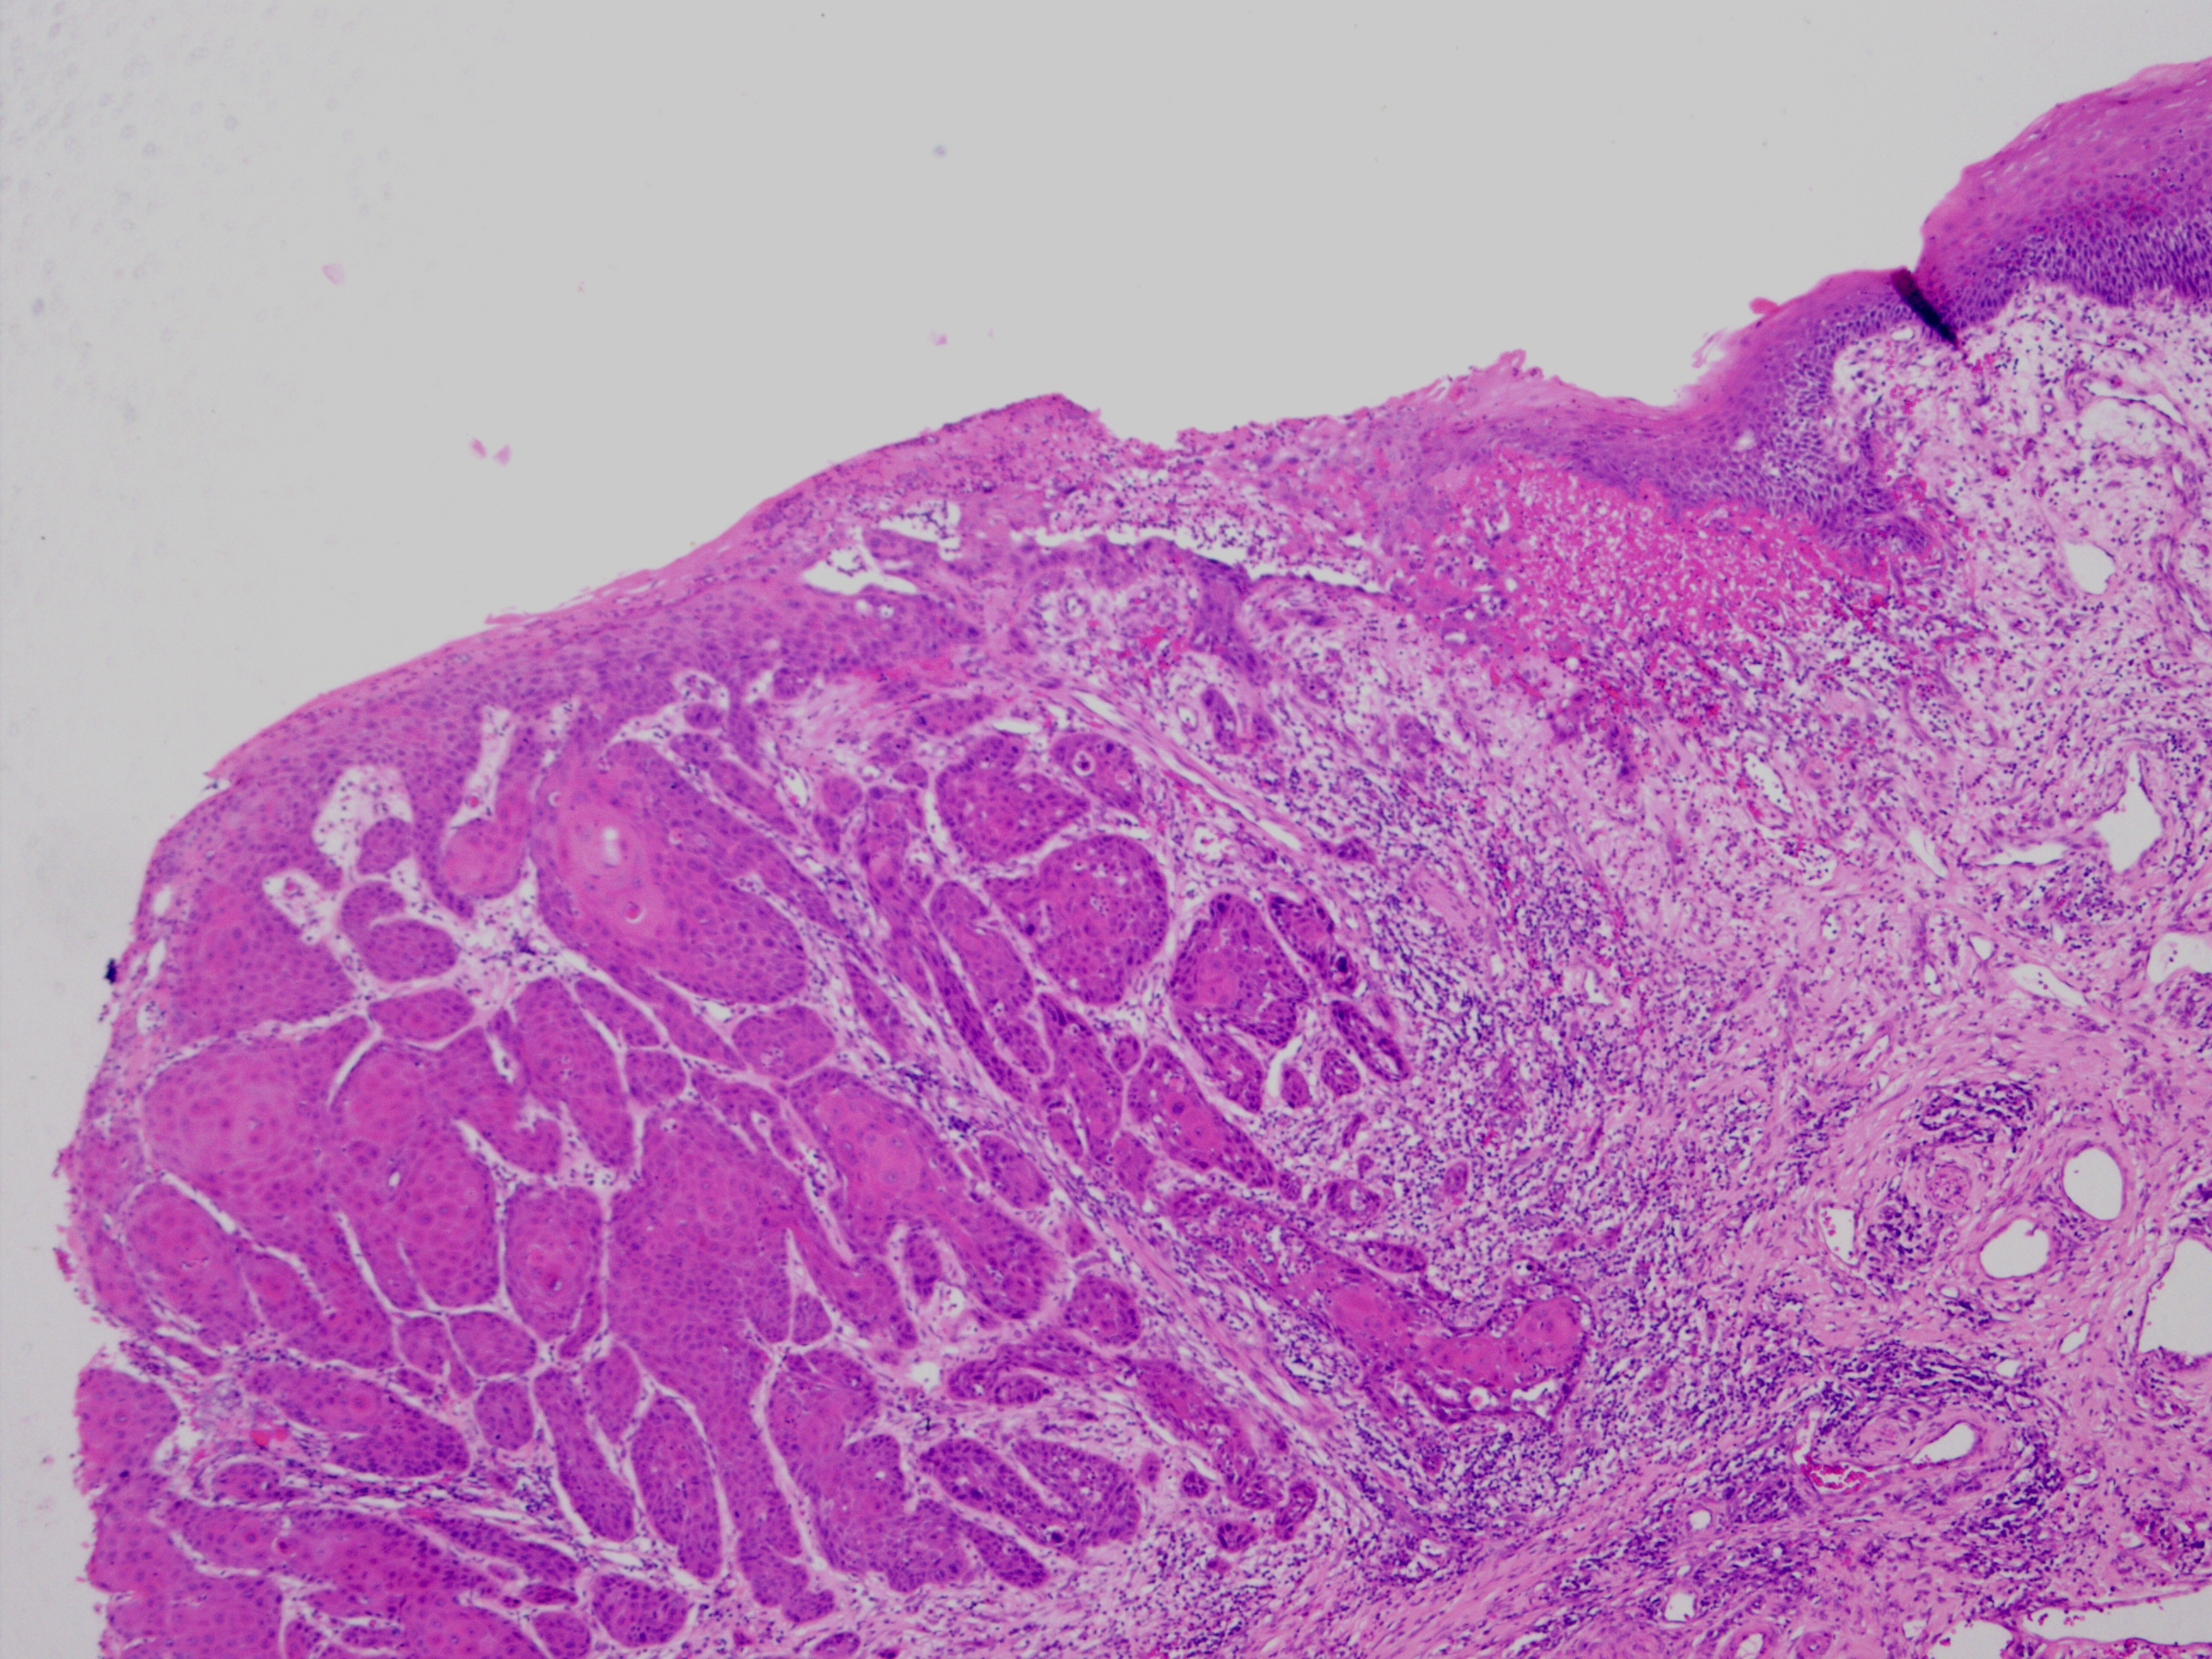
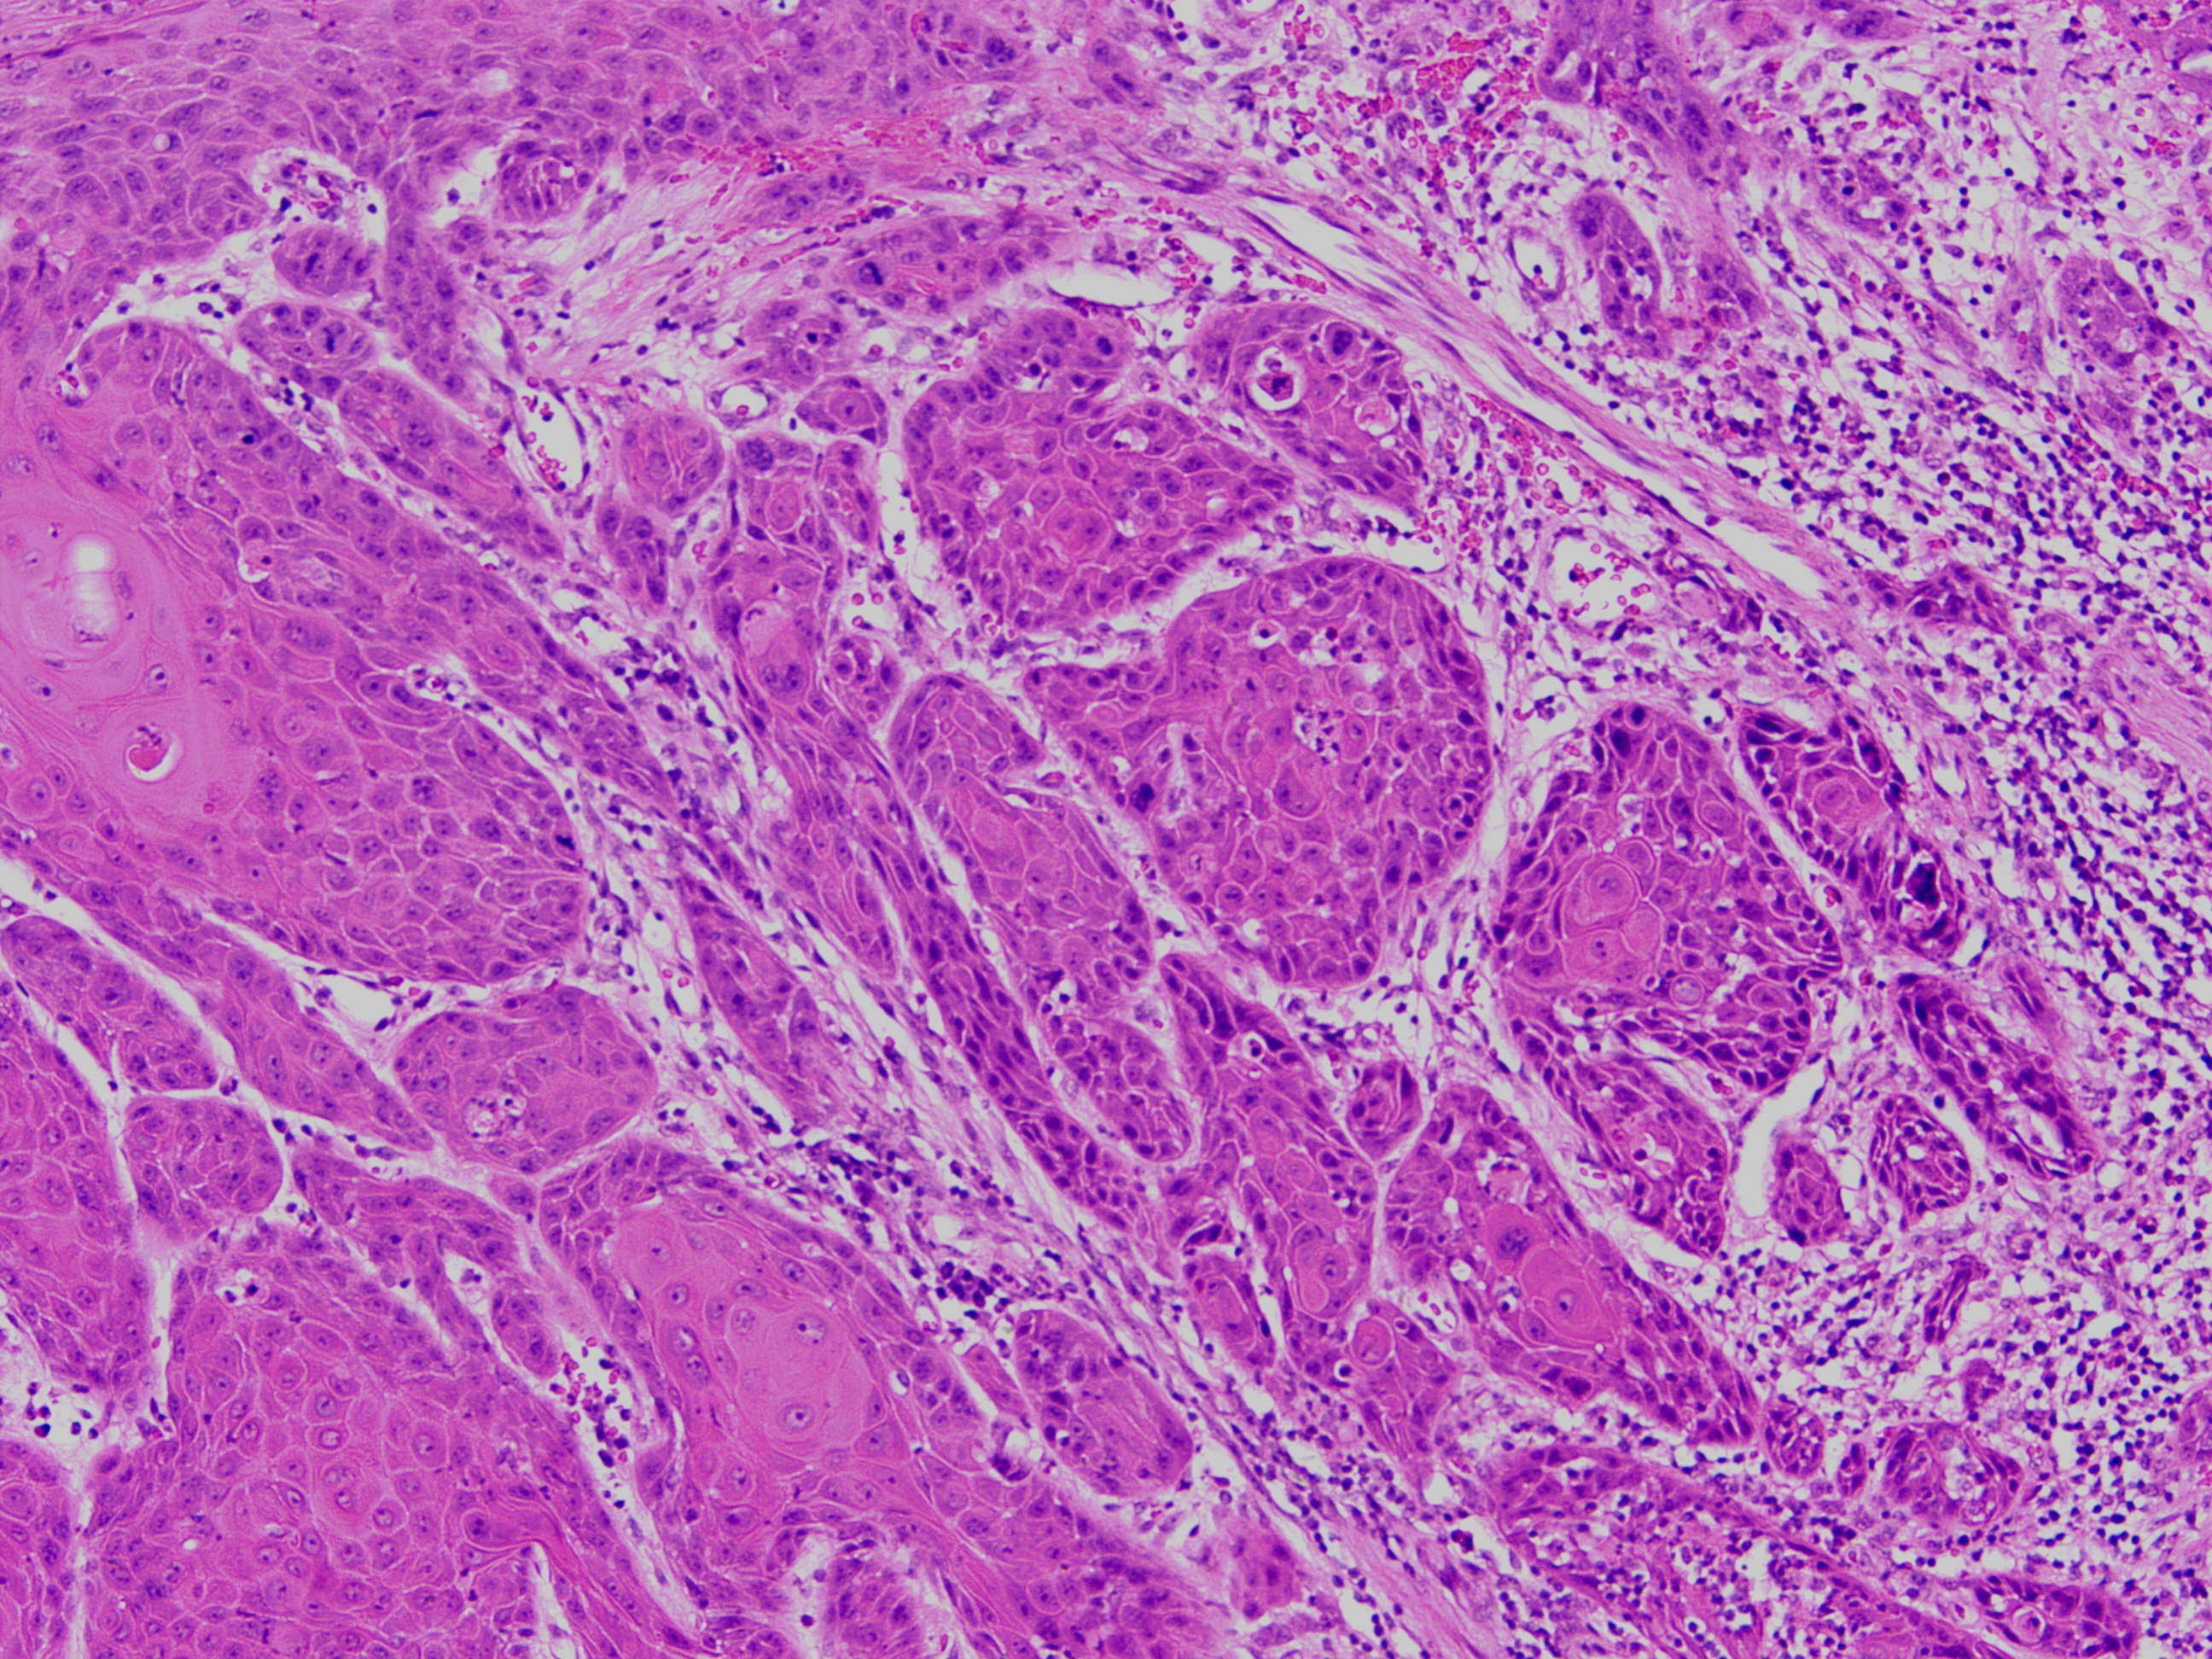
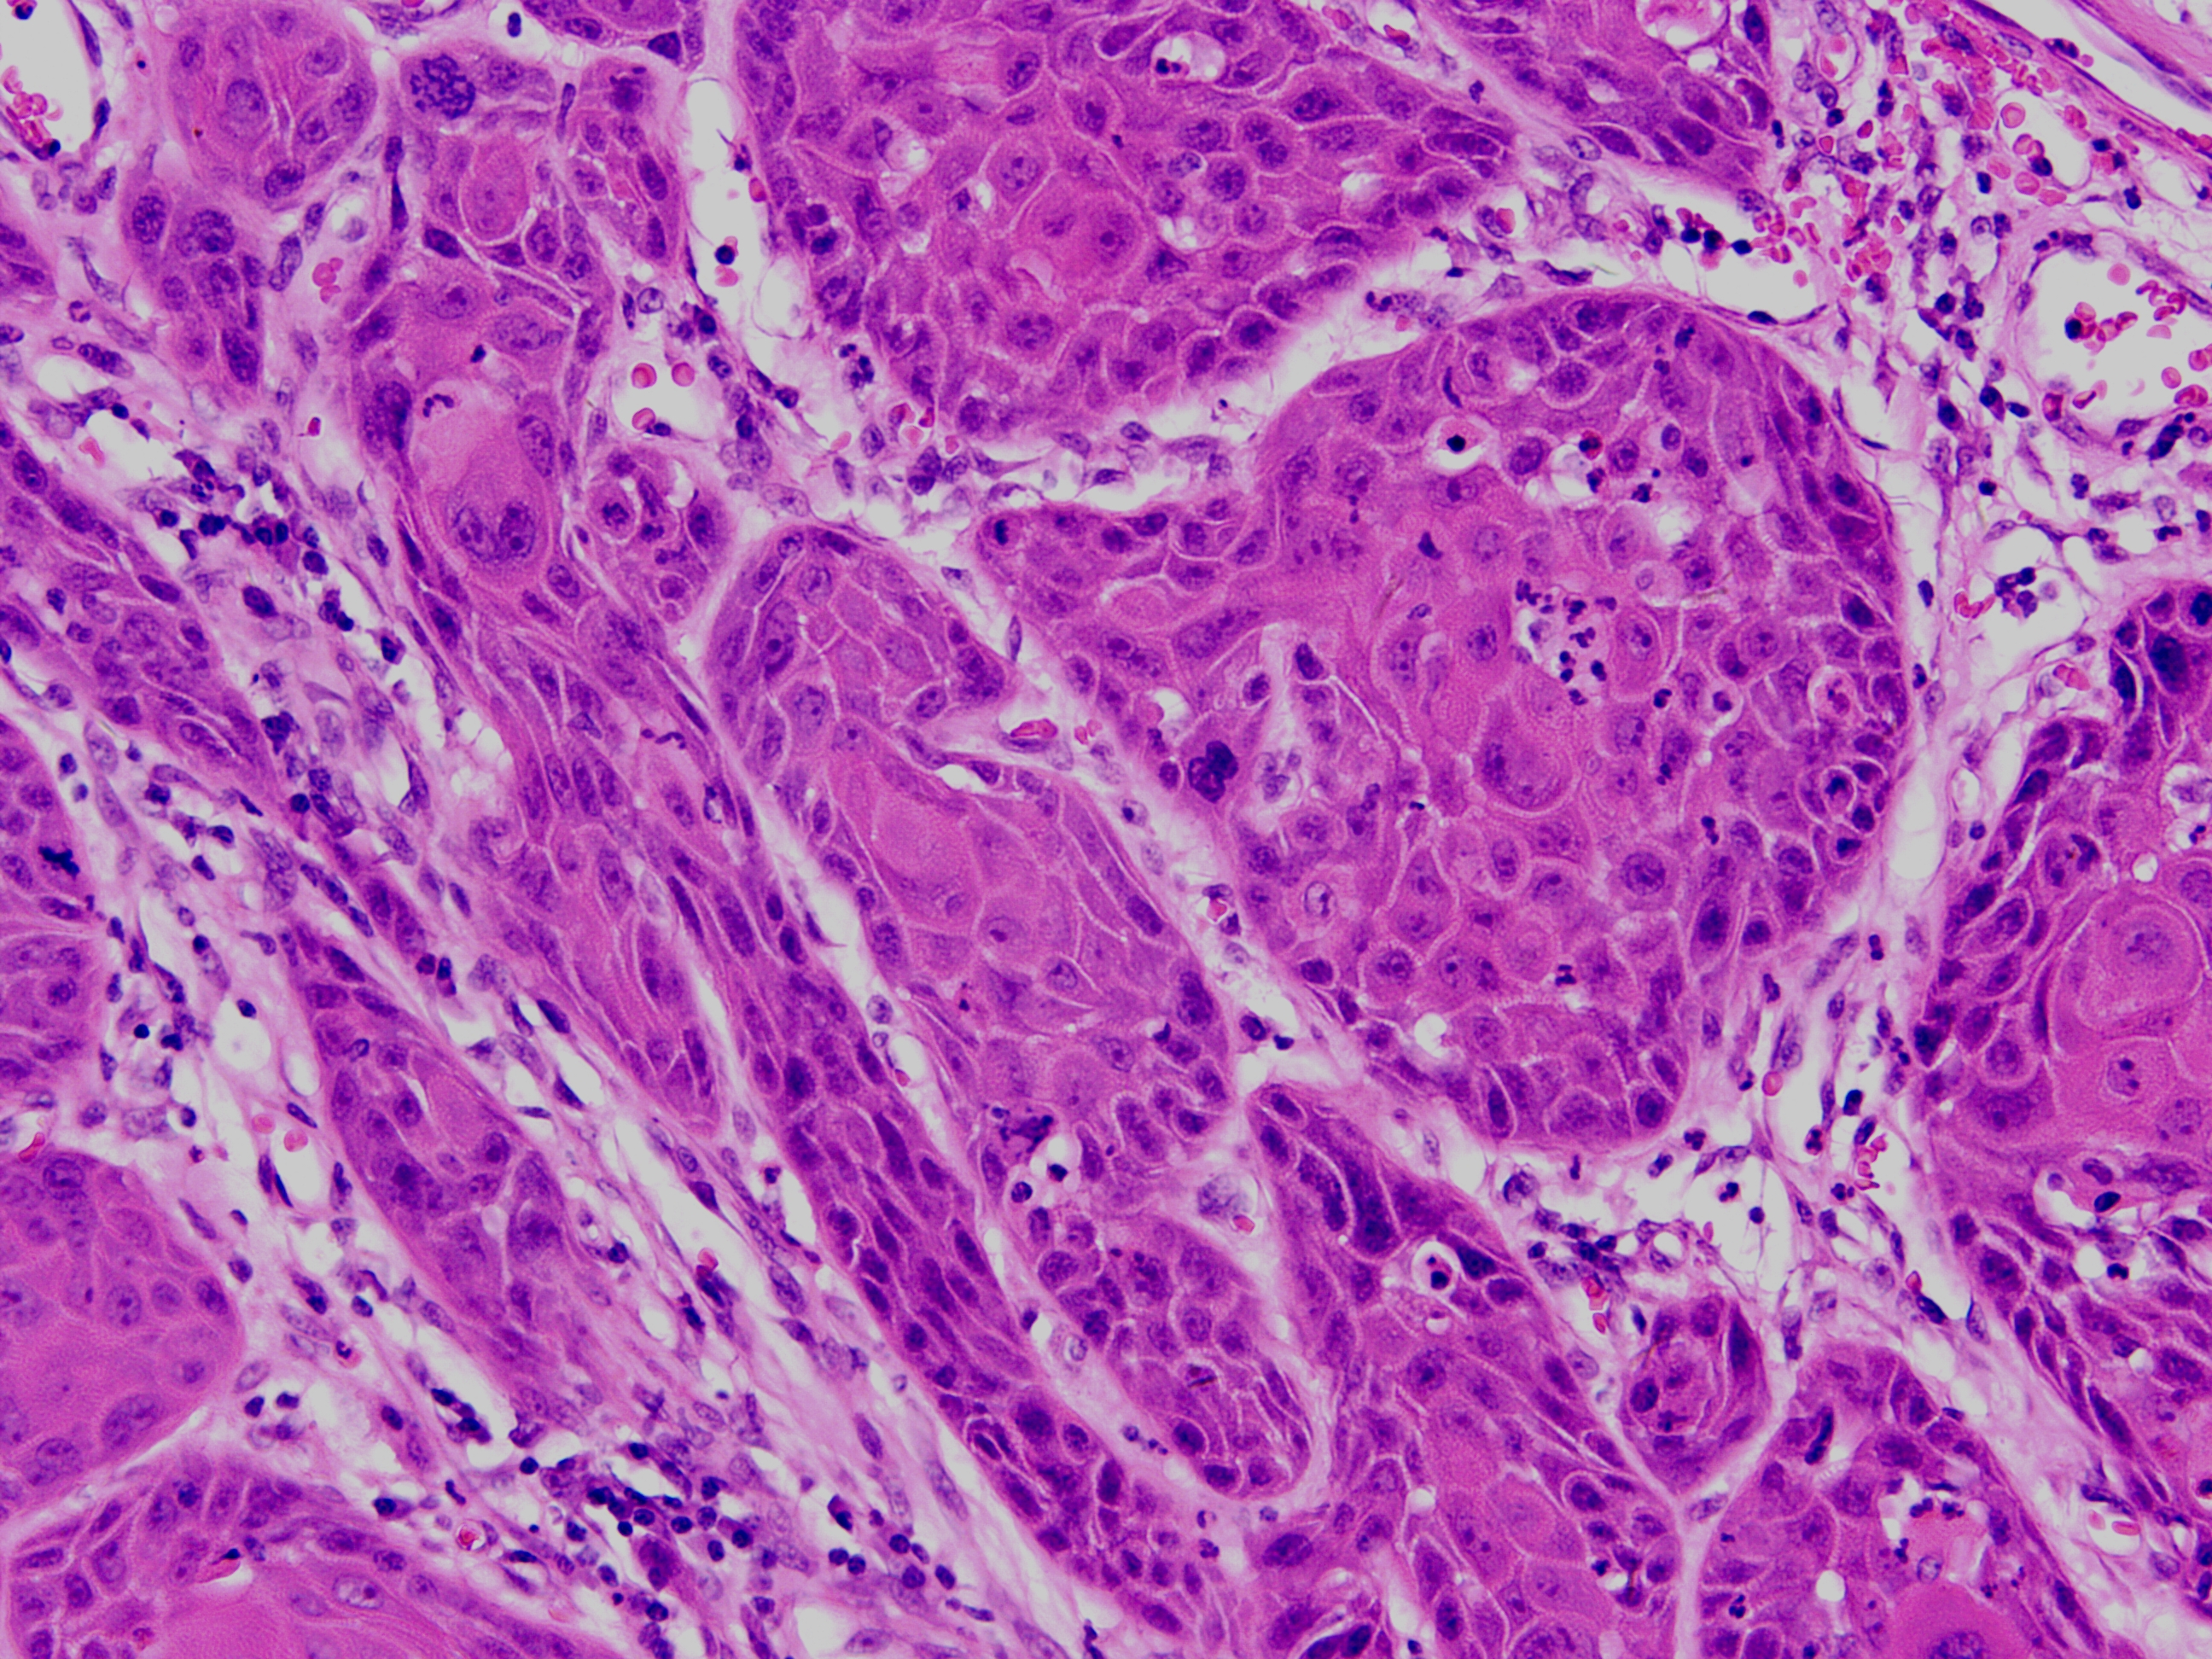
Hematoxylin and eosin section from the tongue, with the tumor photographed through the microscope at ×40, ×100 and ×200, in that order.
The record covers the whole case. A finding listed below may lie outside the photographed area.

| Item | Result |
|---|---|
| Diagnosis | squamous cell carcinoma |
| Histologic grade | moderately differentiated |
| Perineural invasion | none recorded |
| Vascular invasion | none recorded |
| Metastasis to head and neck lymph nodes | none recorded |
| Surgical margin | negative |